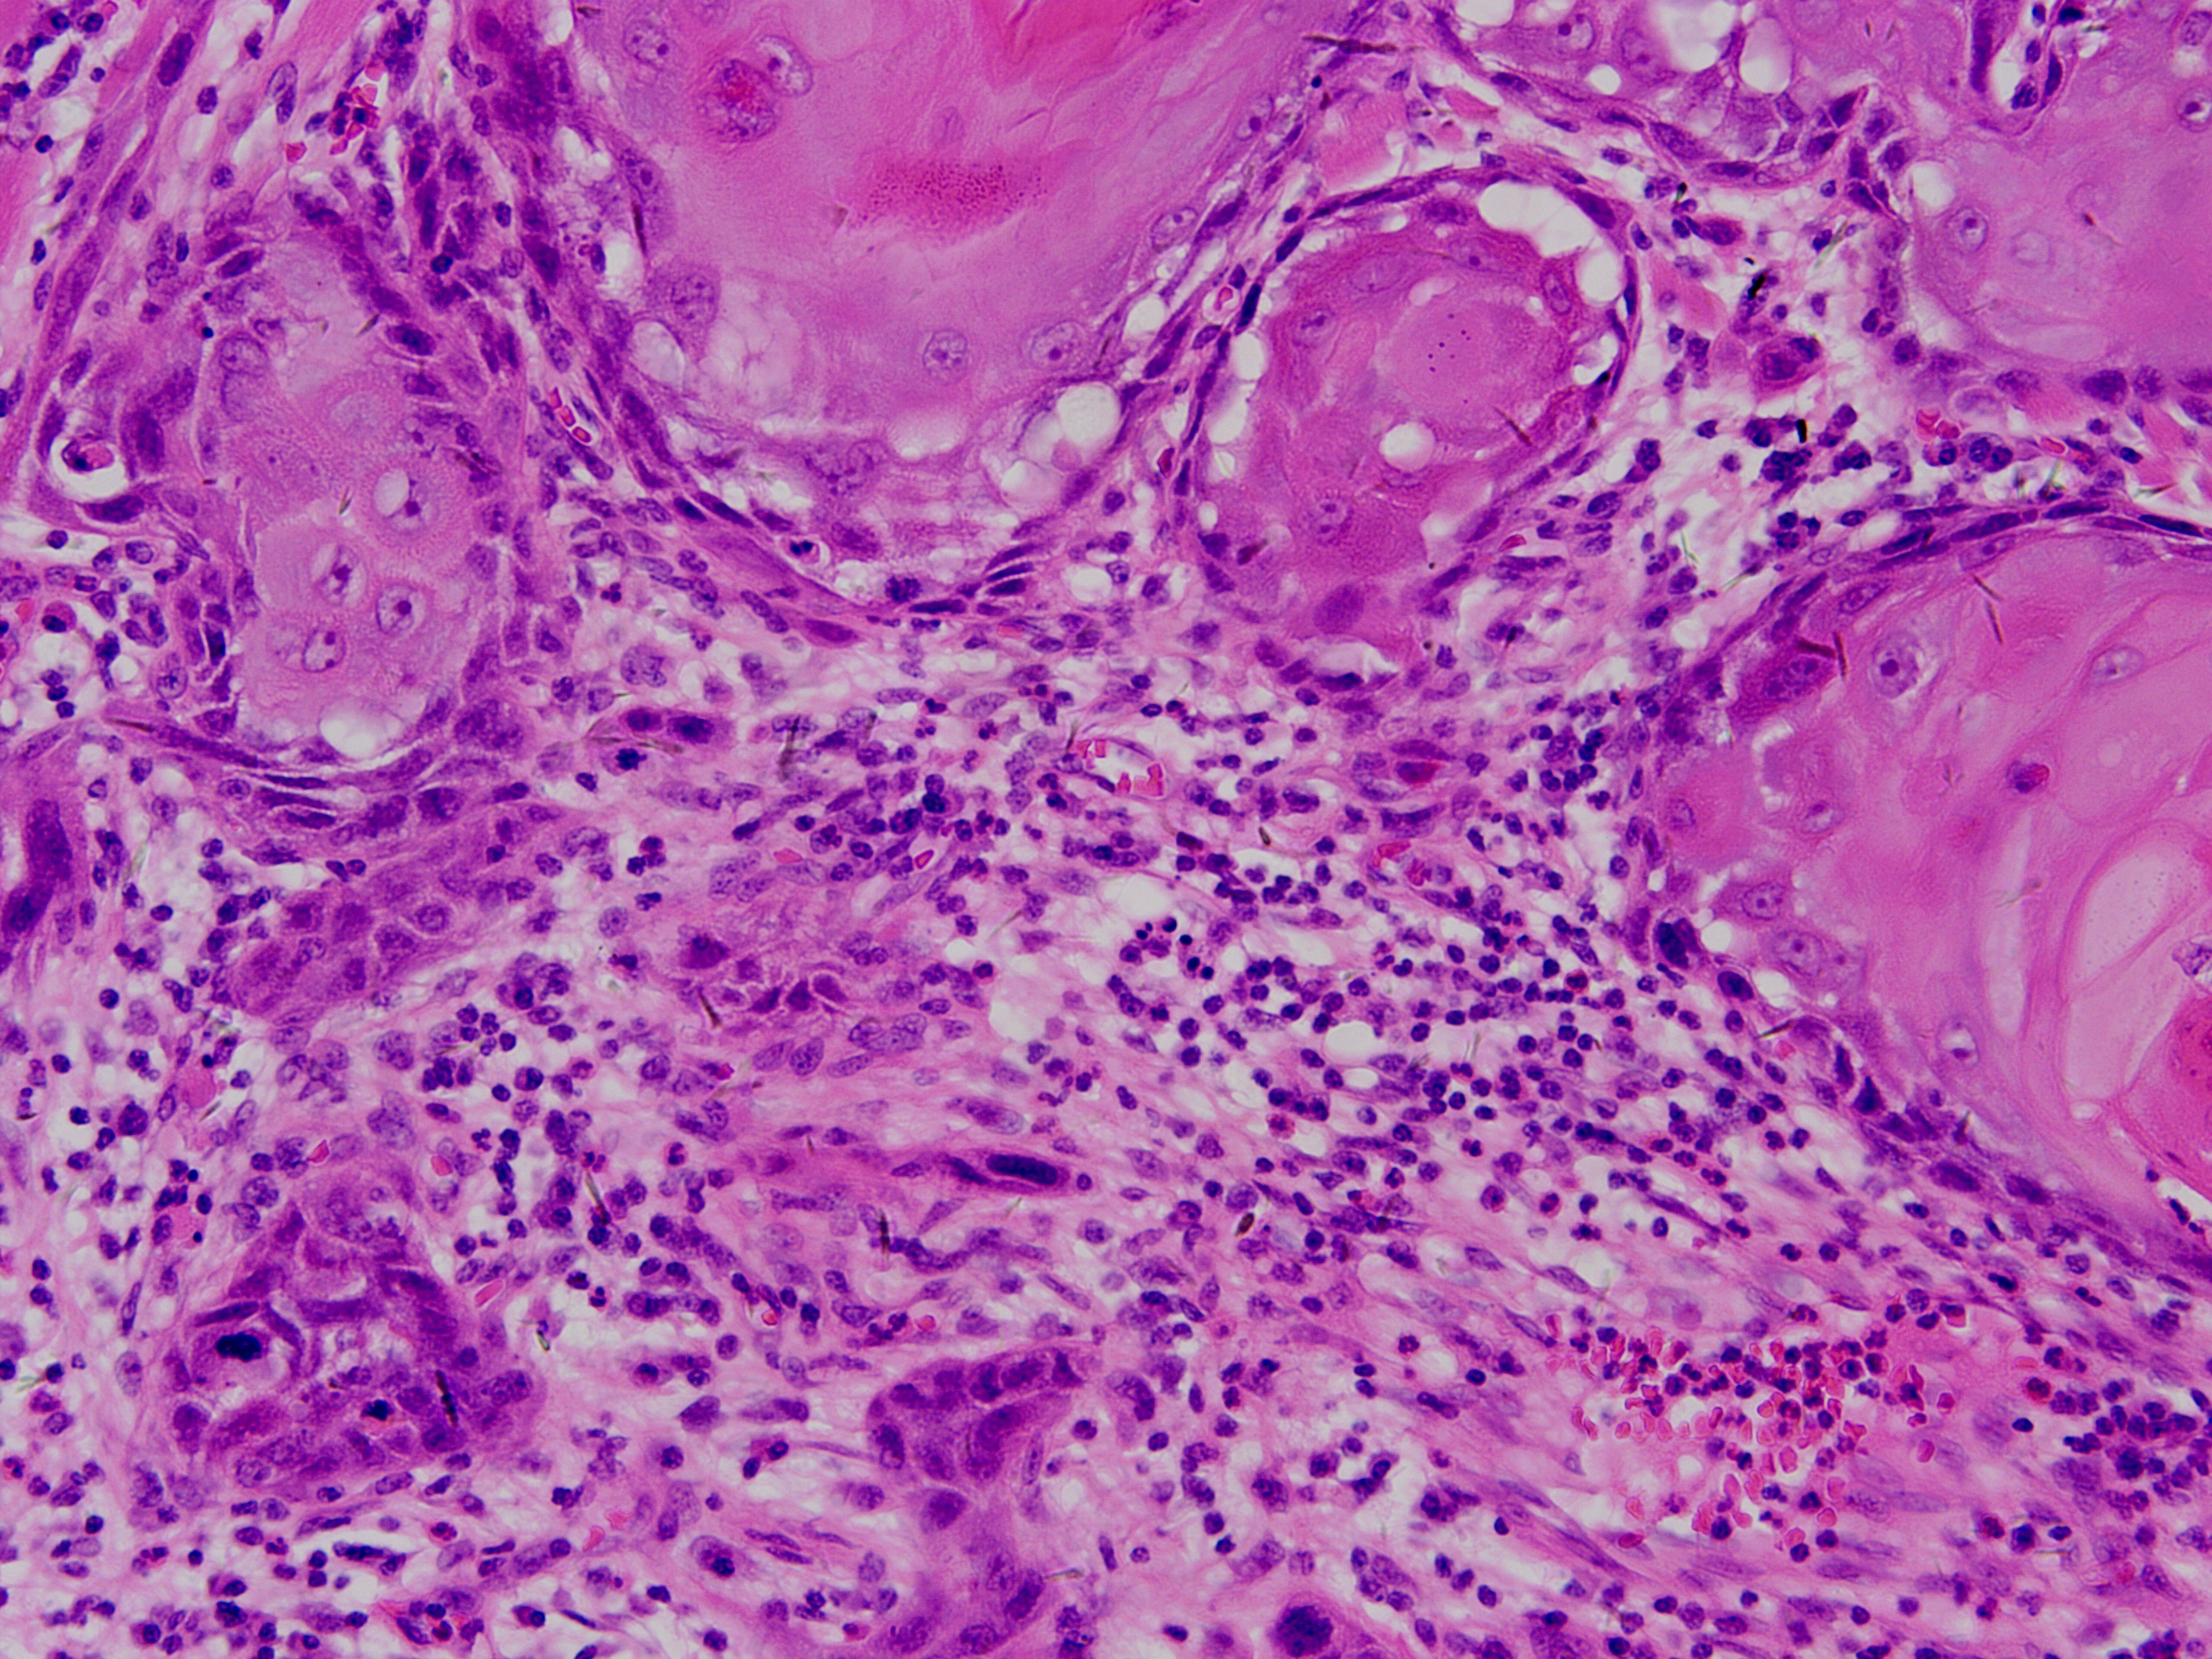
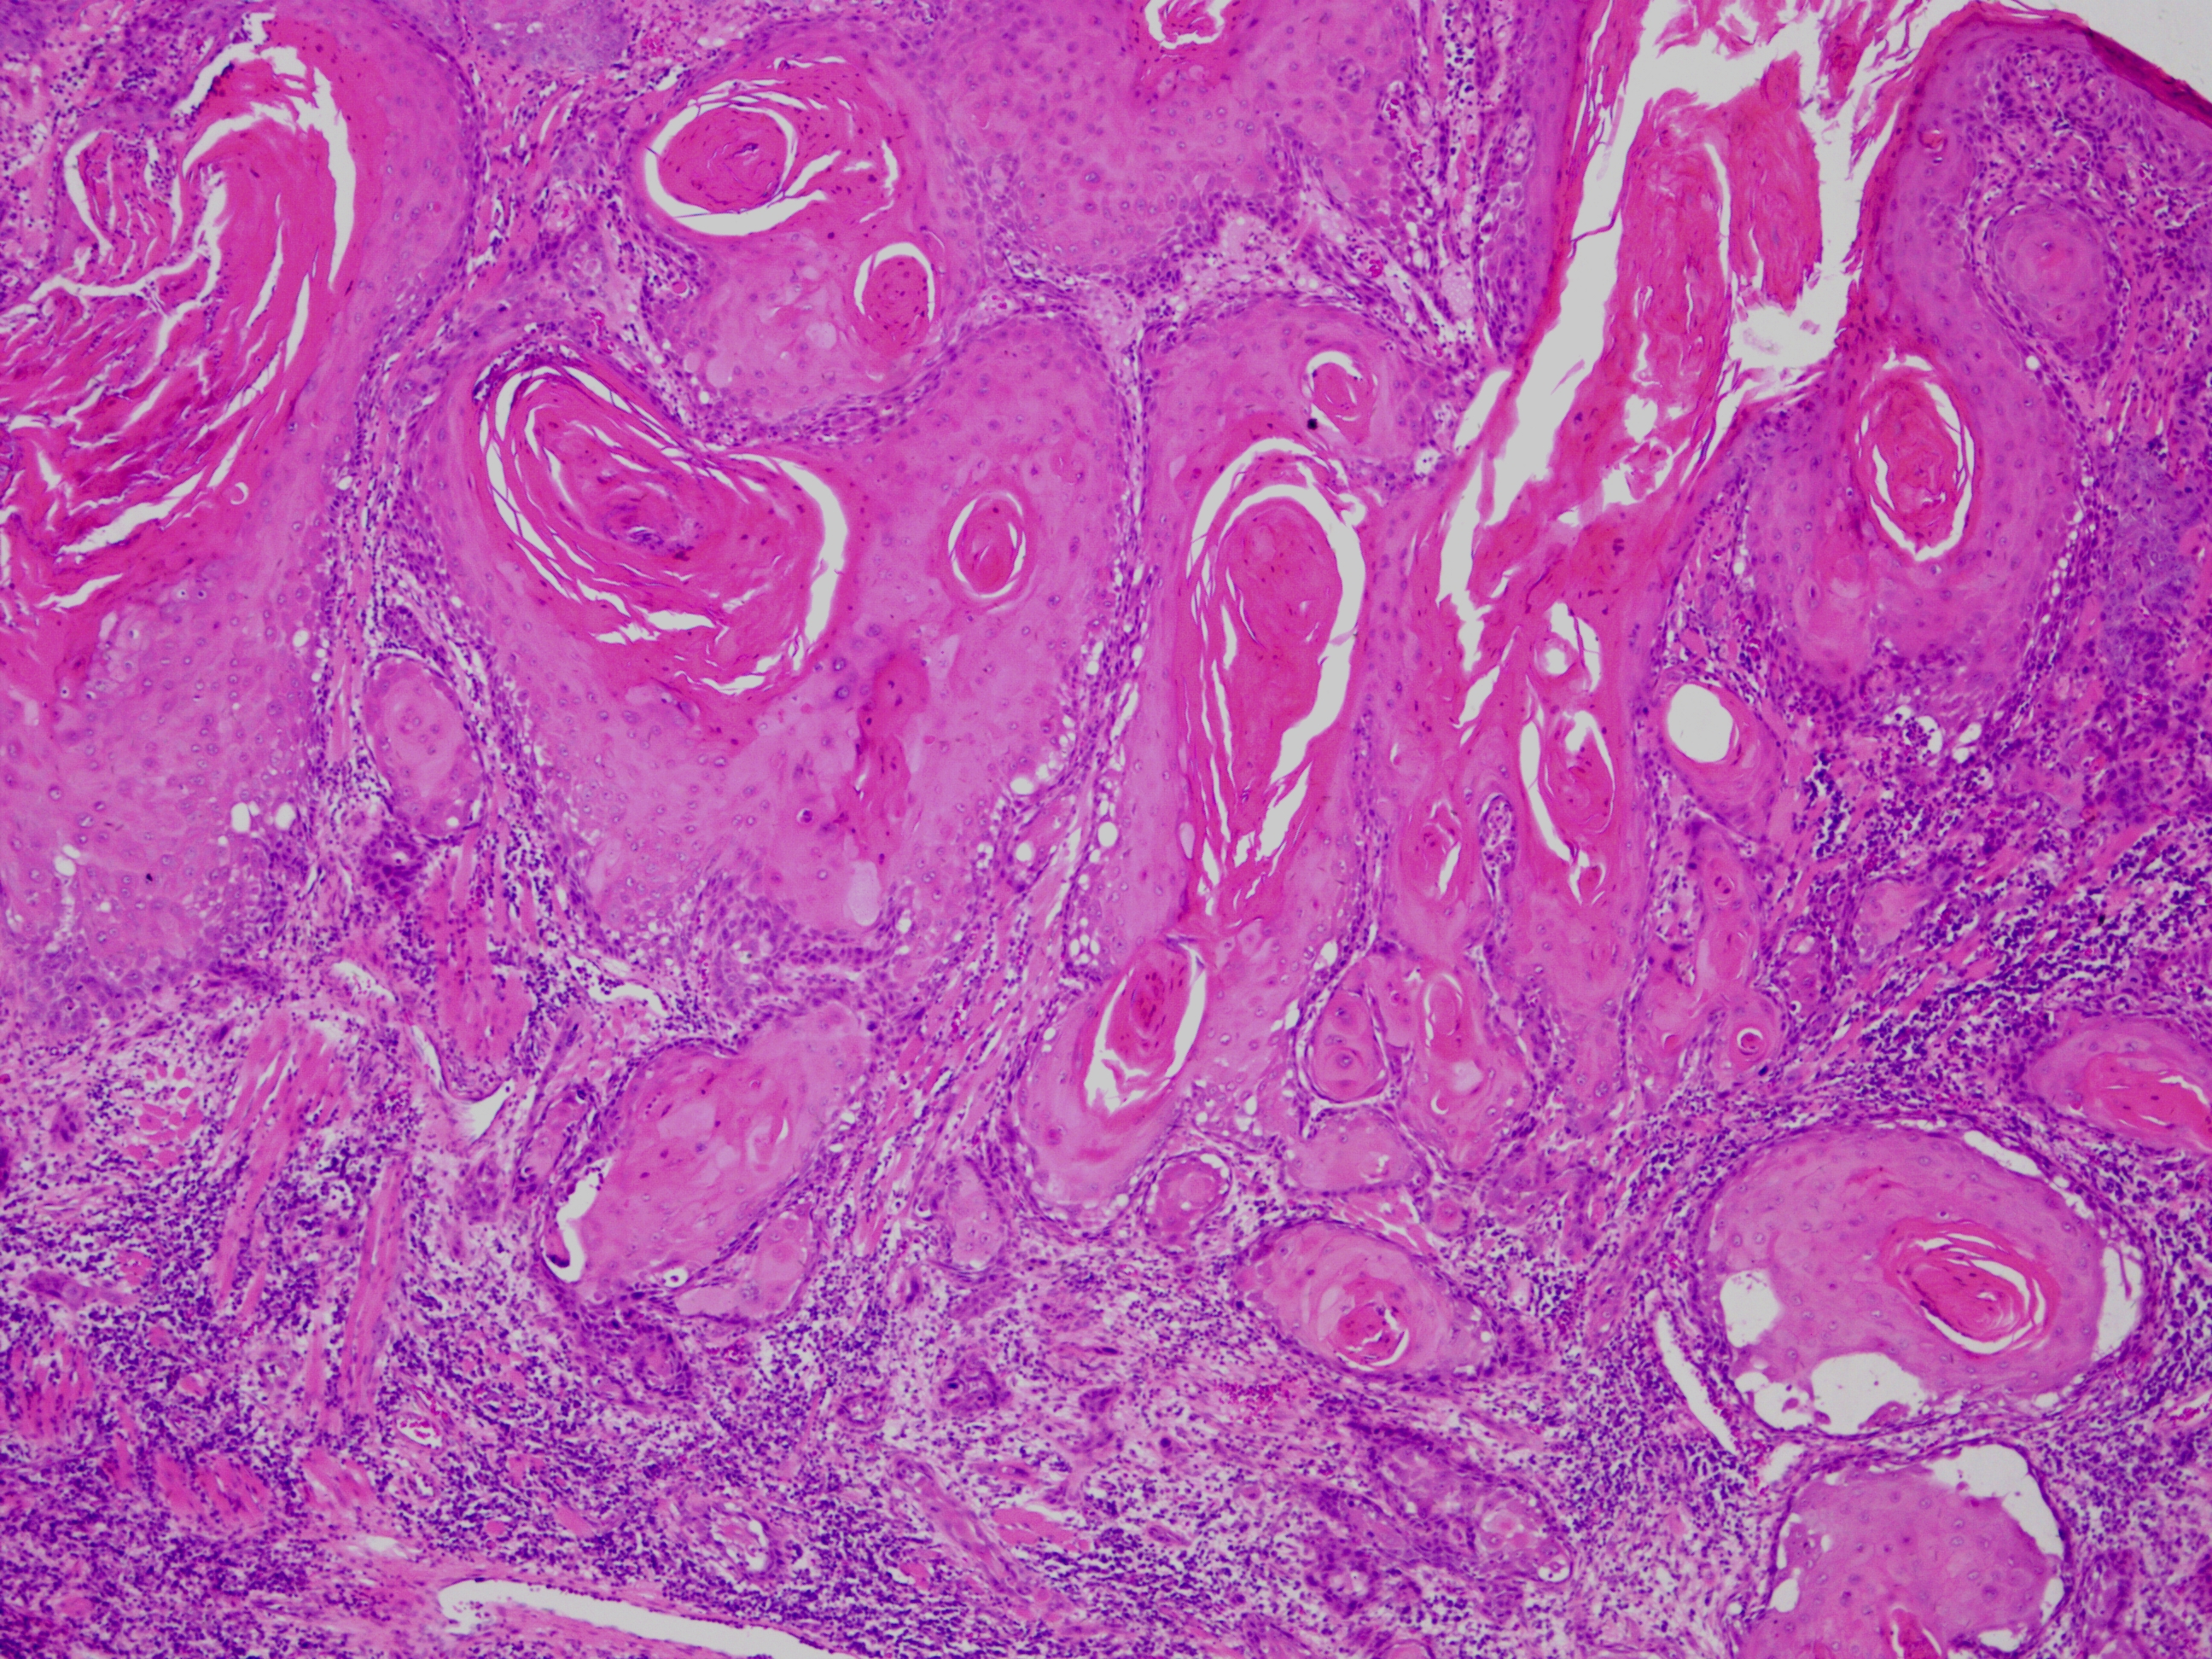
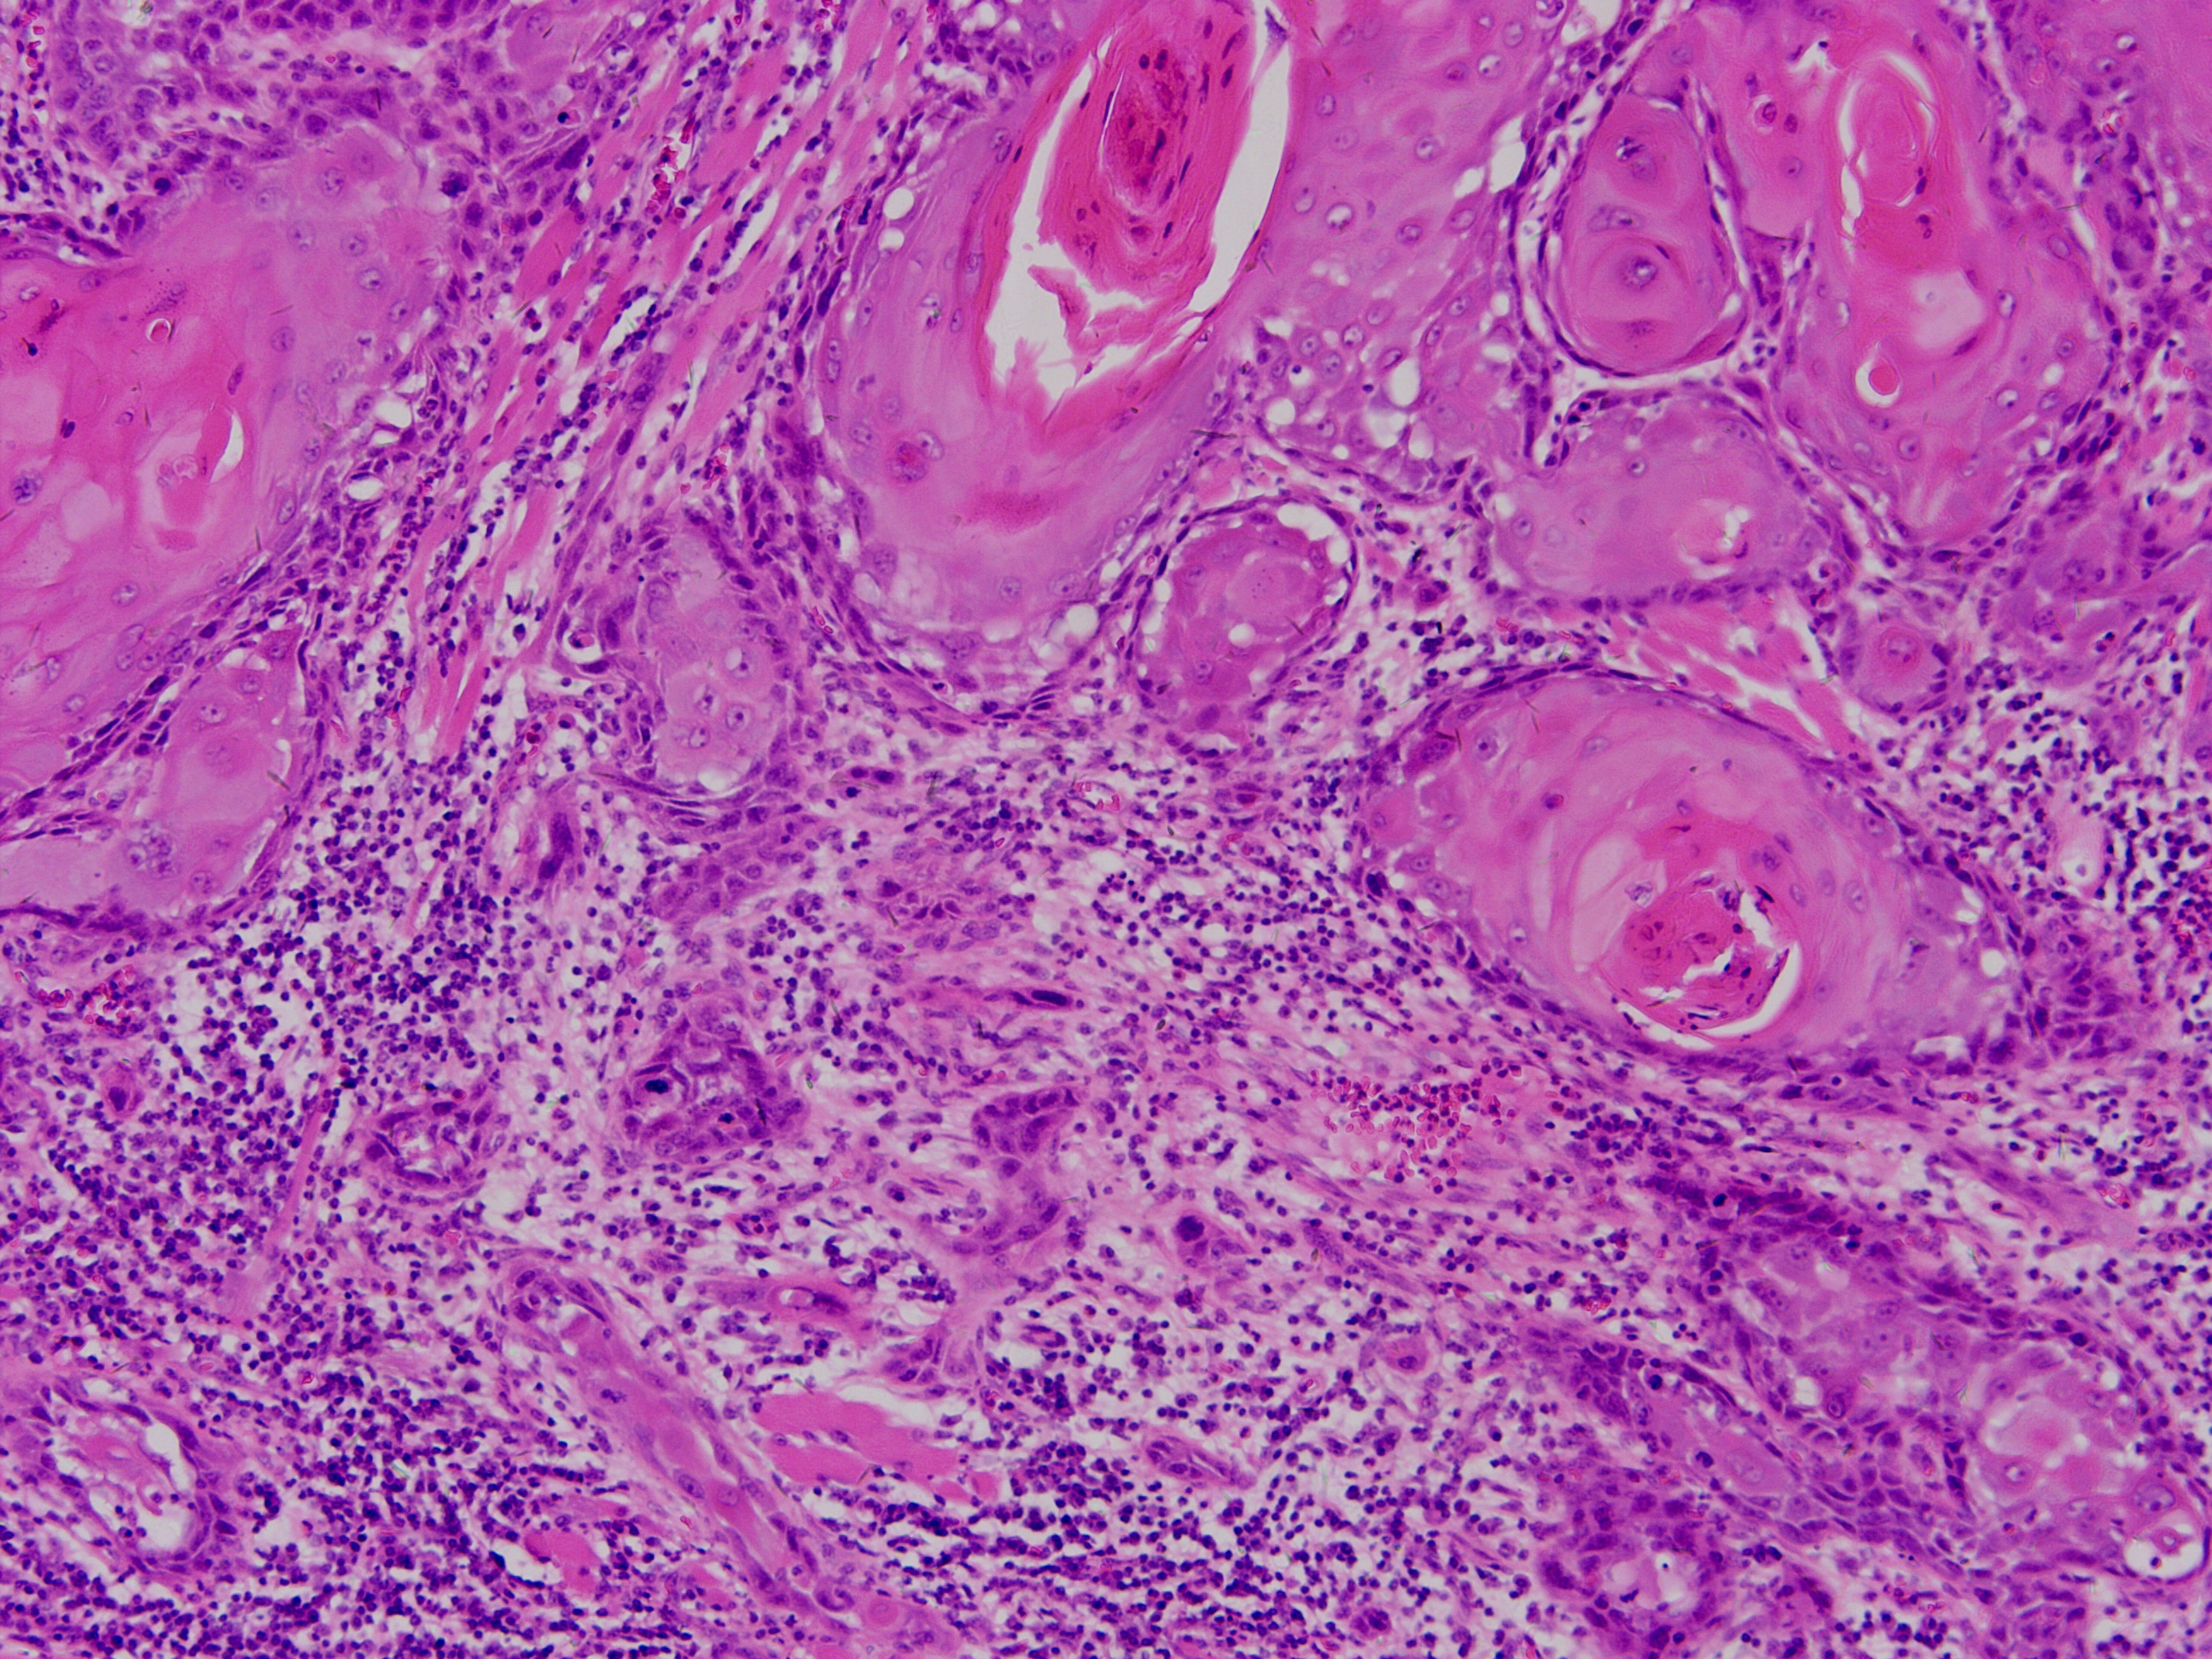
Hematoxylin and eosin section from the mouth or throat, with the tumor core photographed through the microscope at total magnifications of 200×, 40× and 100×, in that order.
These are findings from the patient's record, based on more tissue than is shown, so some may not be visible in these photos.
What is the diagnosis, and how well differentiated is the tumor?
Squamous cell carcinoma, well differentiated.
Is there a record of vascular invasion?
No.
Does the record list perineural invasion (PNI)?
No, none was recorded.
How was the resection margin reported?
Clear of tumor.